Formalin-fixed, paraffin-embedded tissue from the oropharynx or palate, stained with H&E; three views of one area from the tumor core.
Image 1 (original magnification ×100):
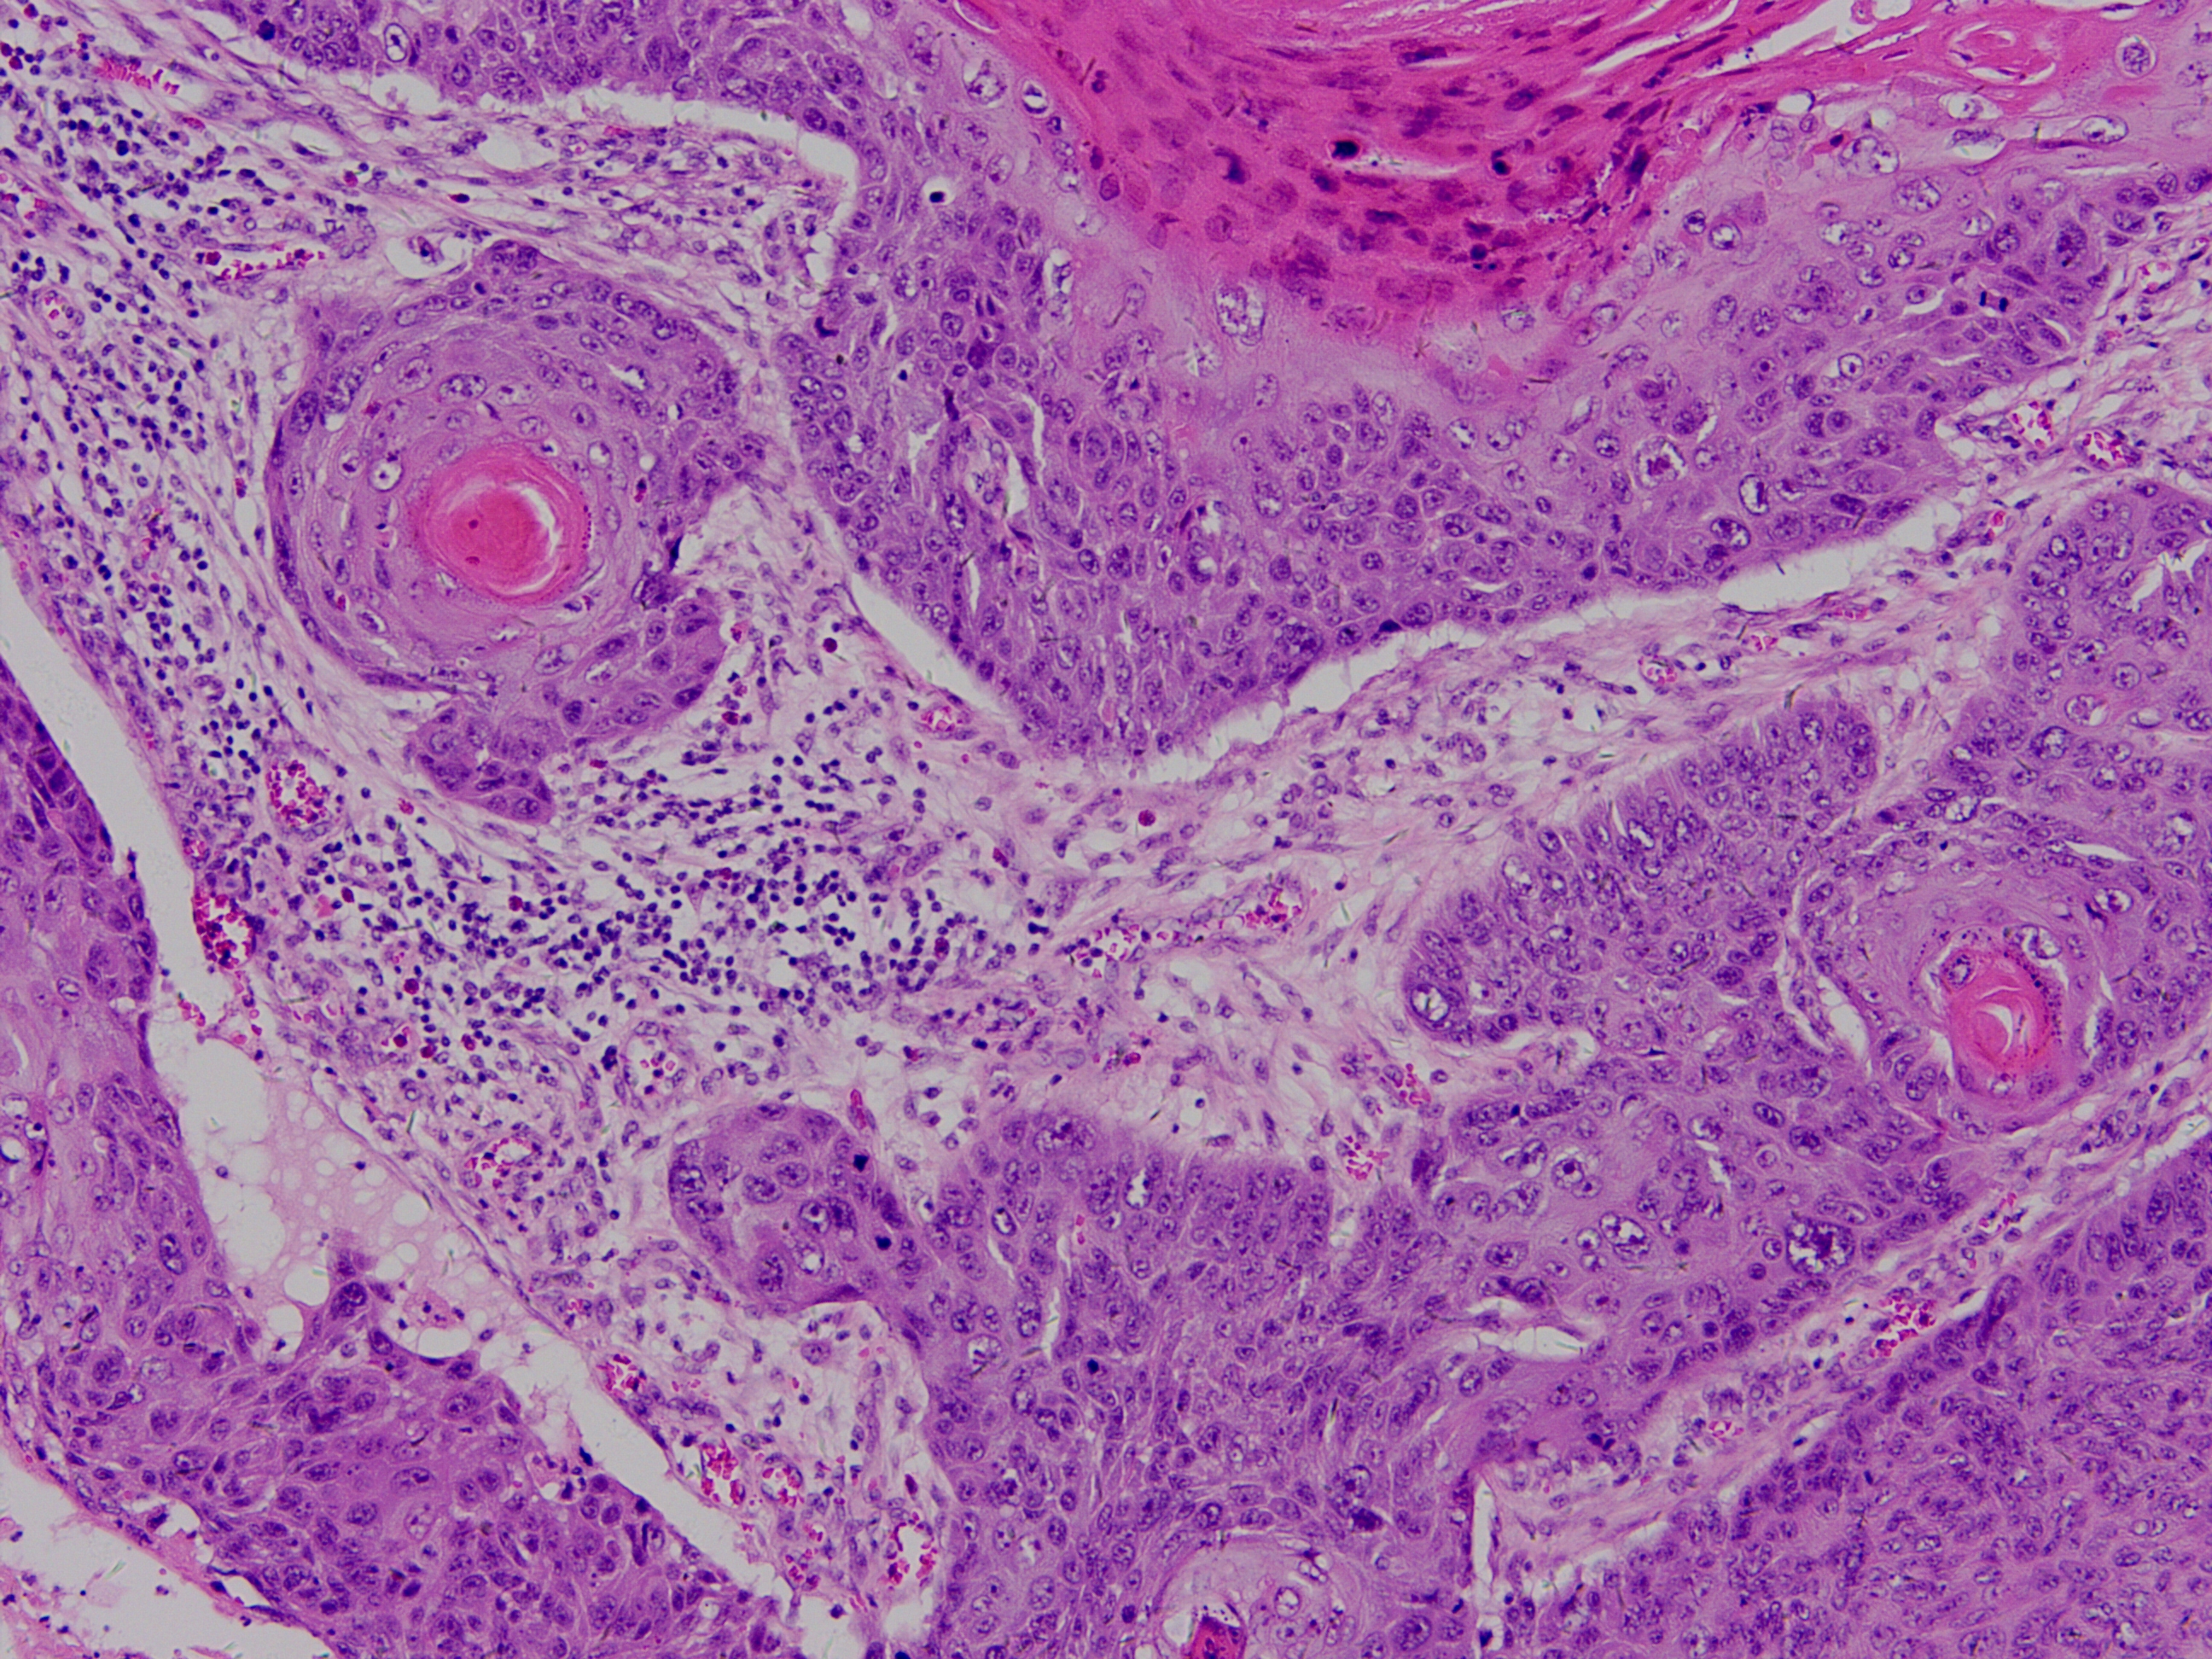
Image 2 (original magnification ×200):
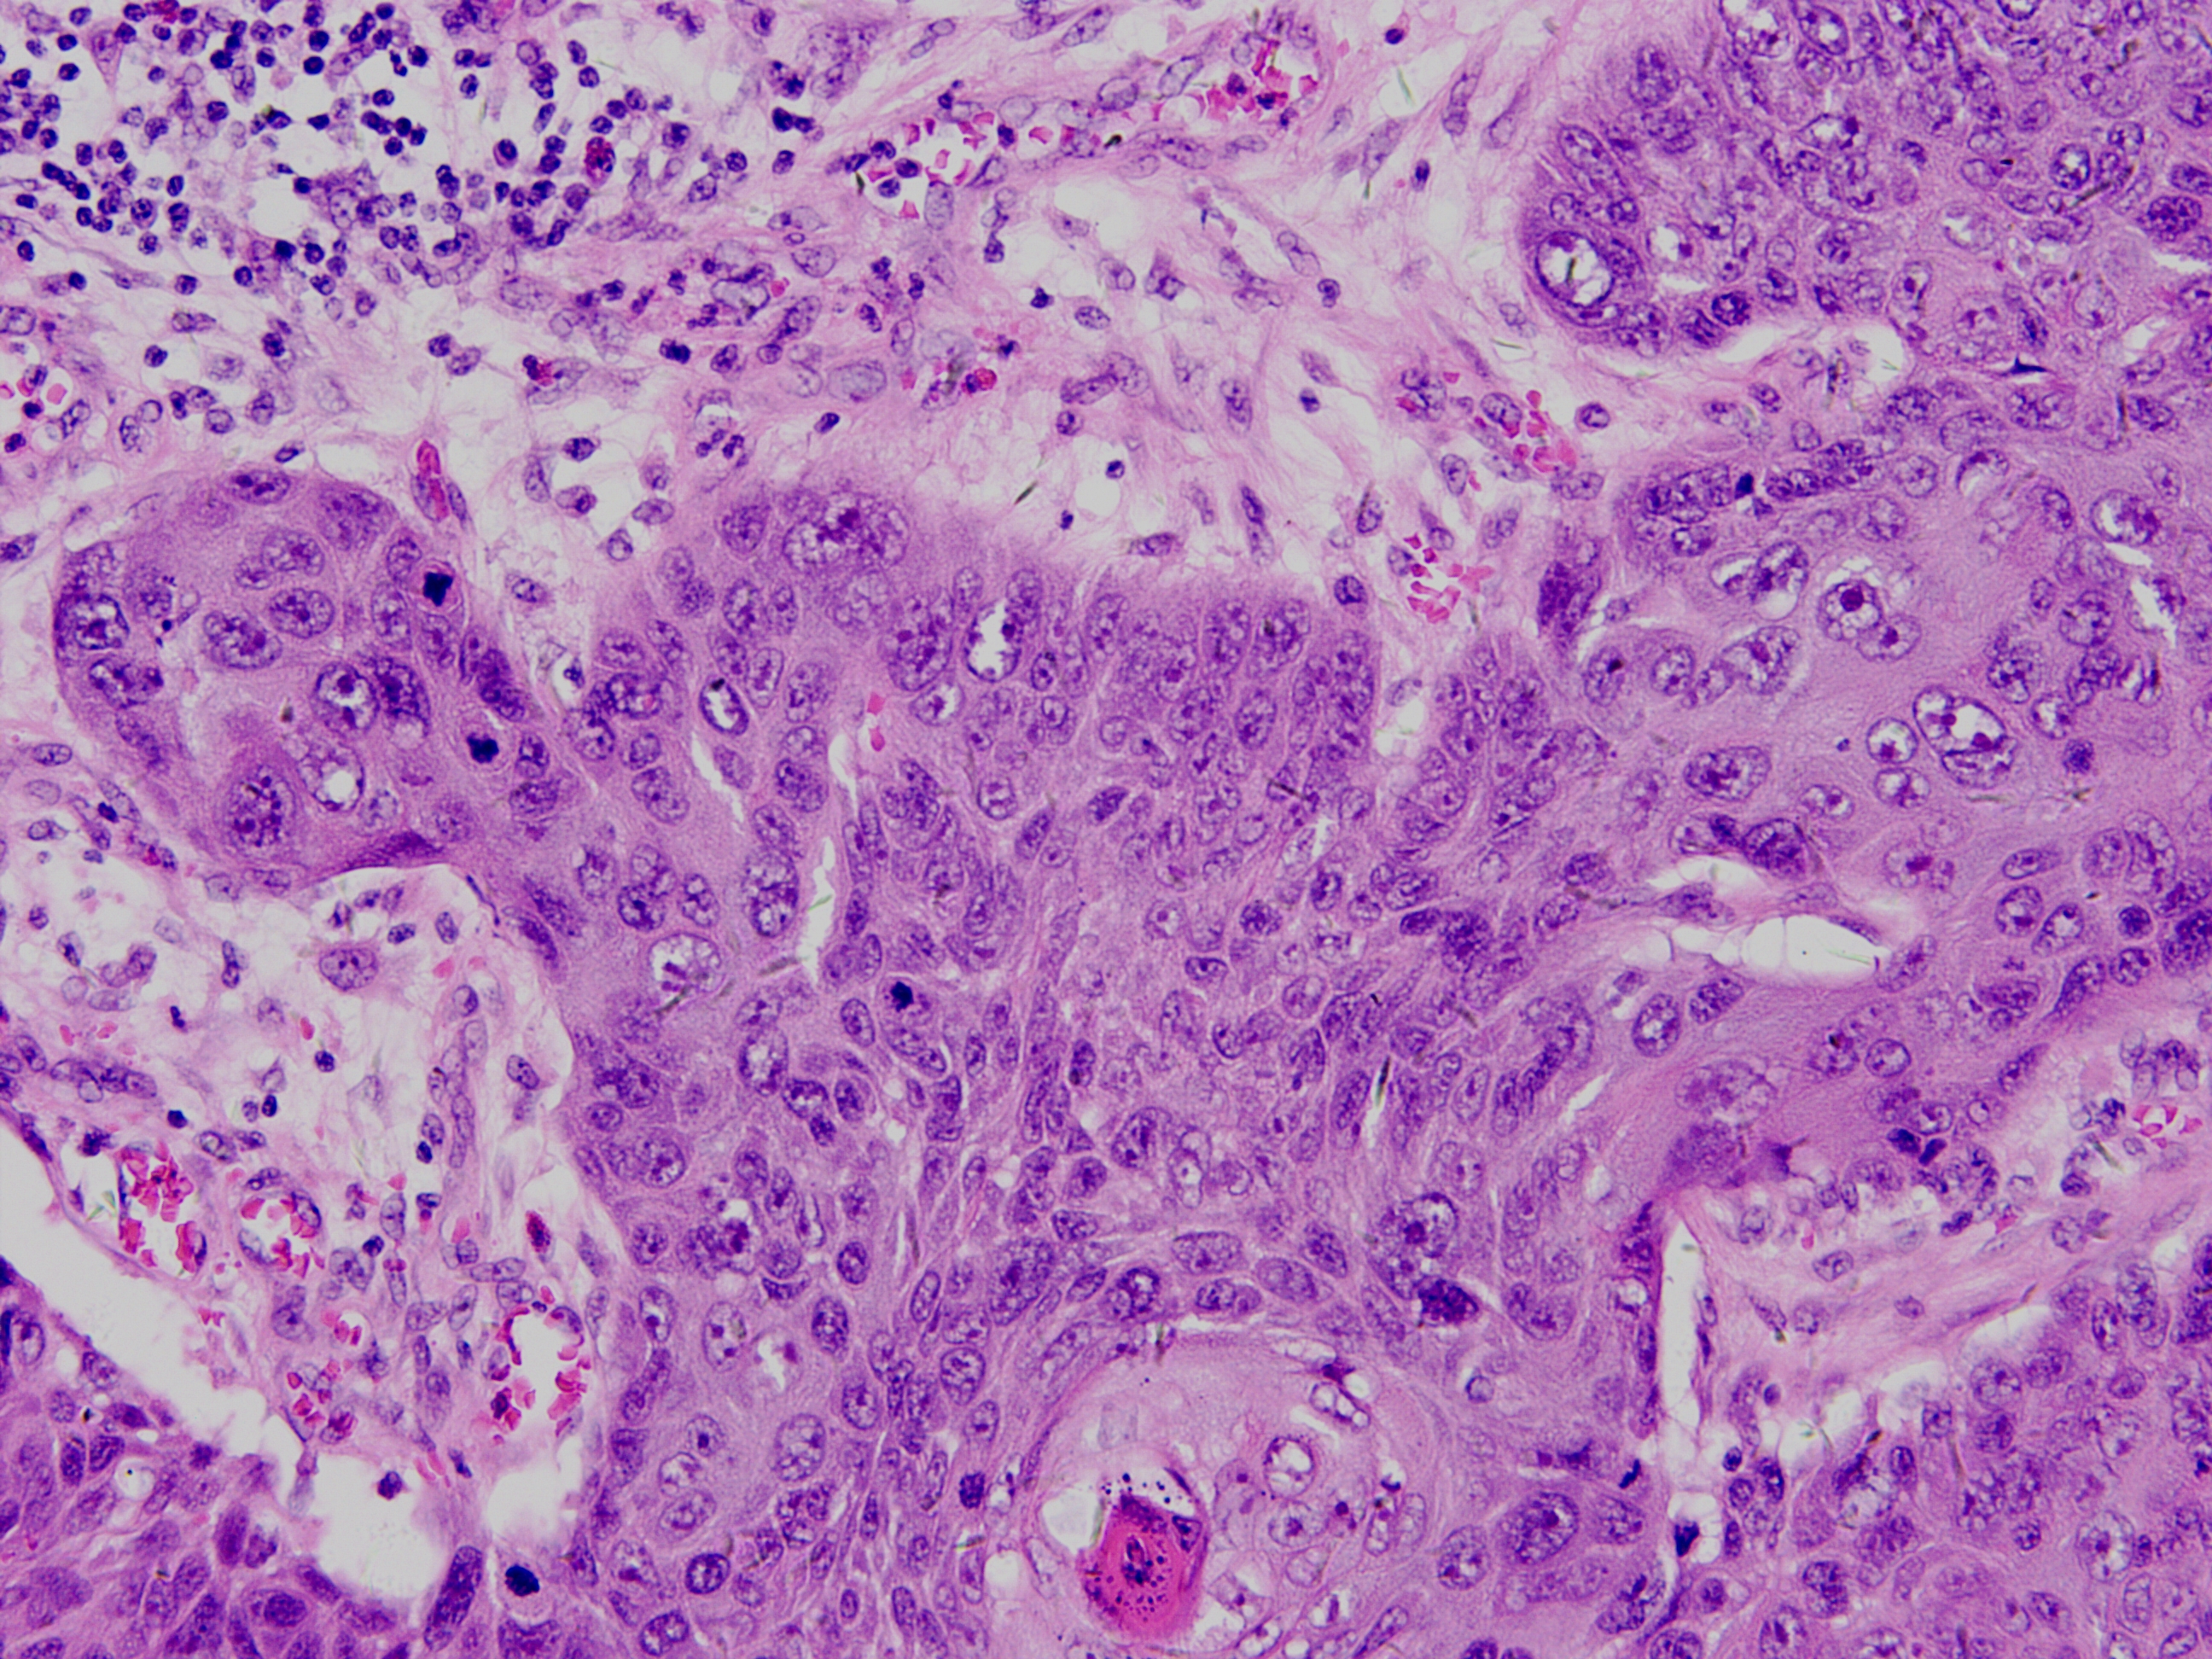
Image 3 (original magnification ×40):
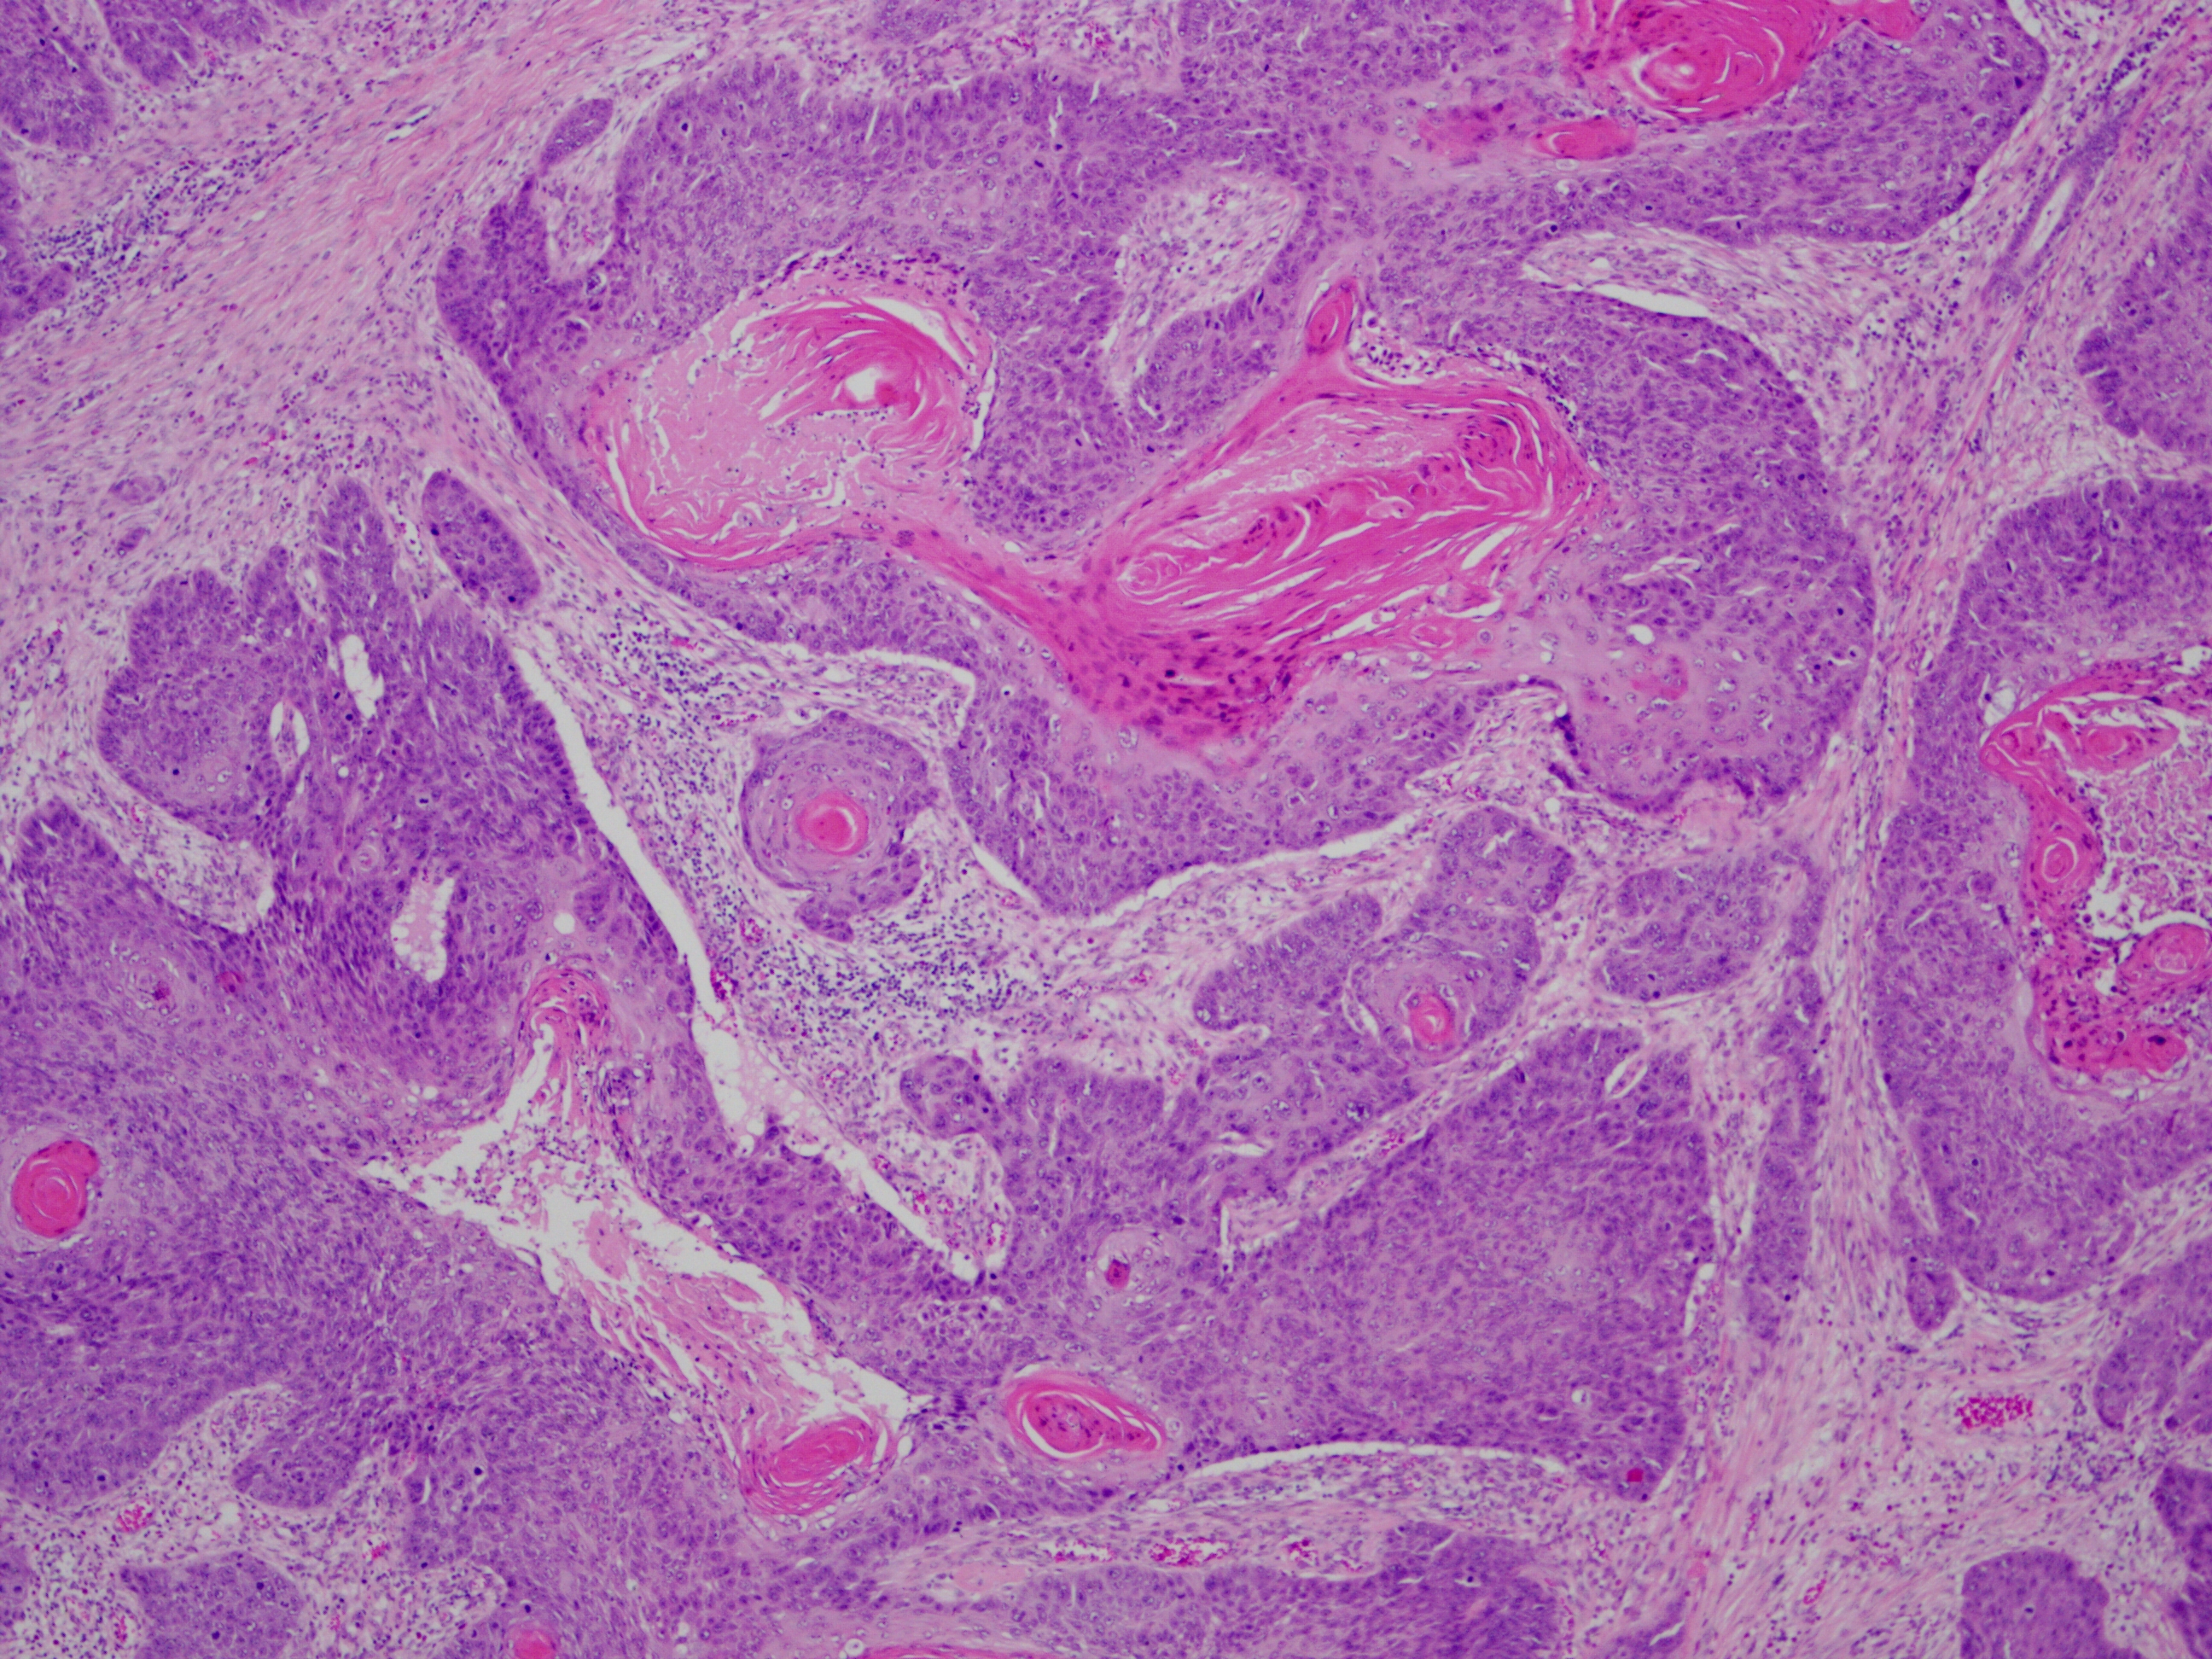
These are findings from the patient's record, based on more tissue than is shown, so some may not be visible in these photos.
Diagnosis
Moderately differentiated squamous cell carcinoma.
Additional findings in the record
The record also documents regional lymph node metastasis. There is no record of vascular invasion or perineural invasion (PNI). The record gives the resection margin as clear of tumor.